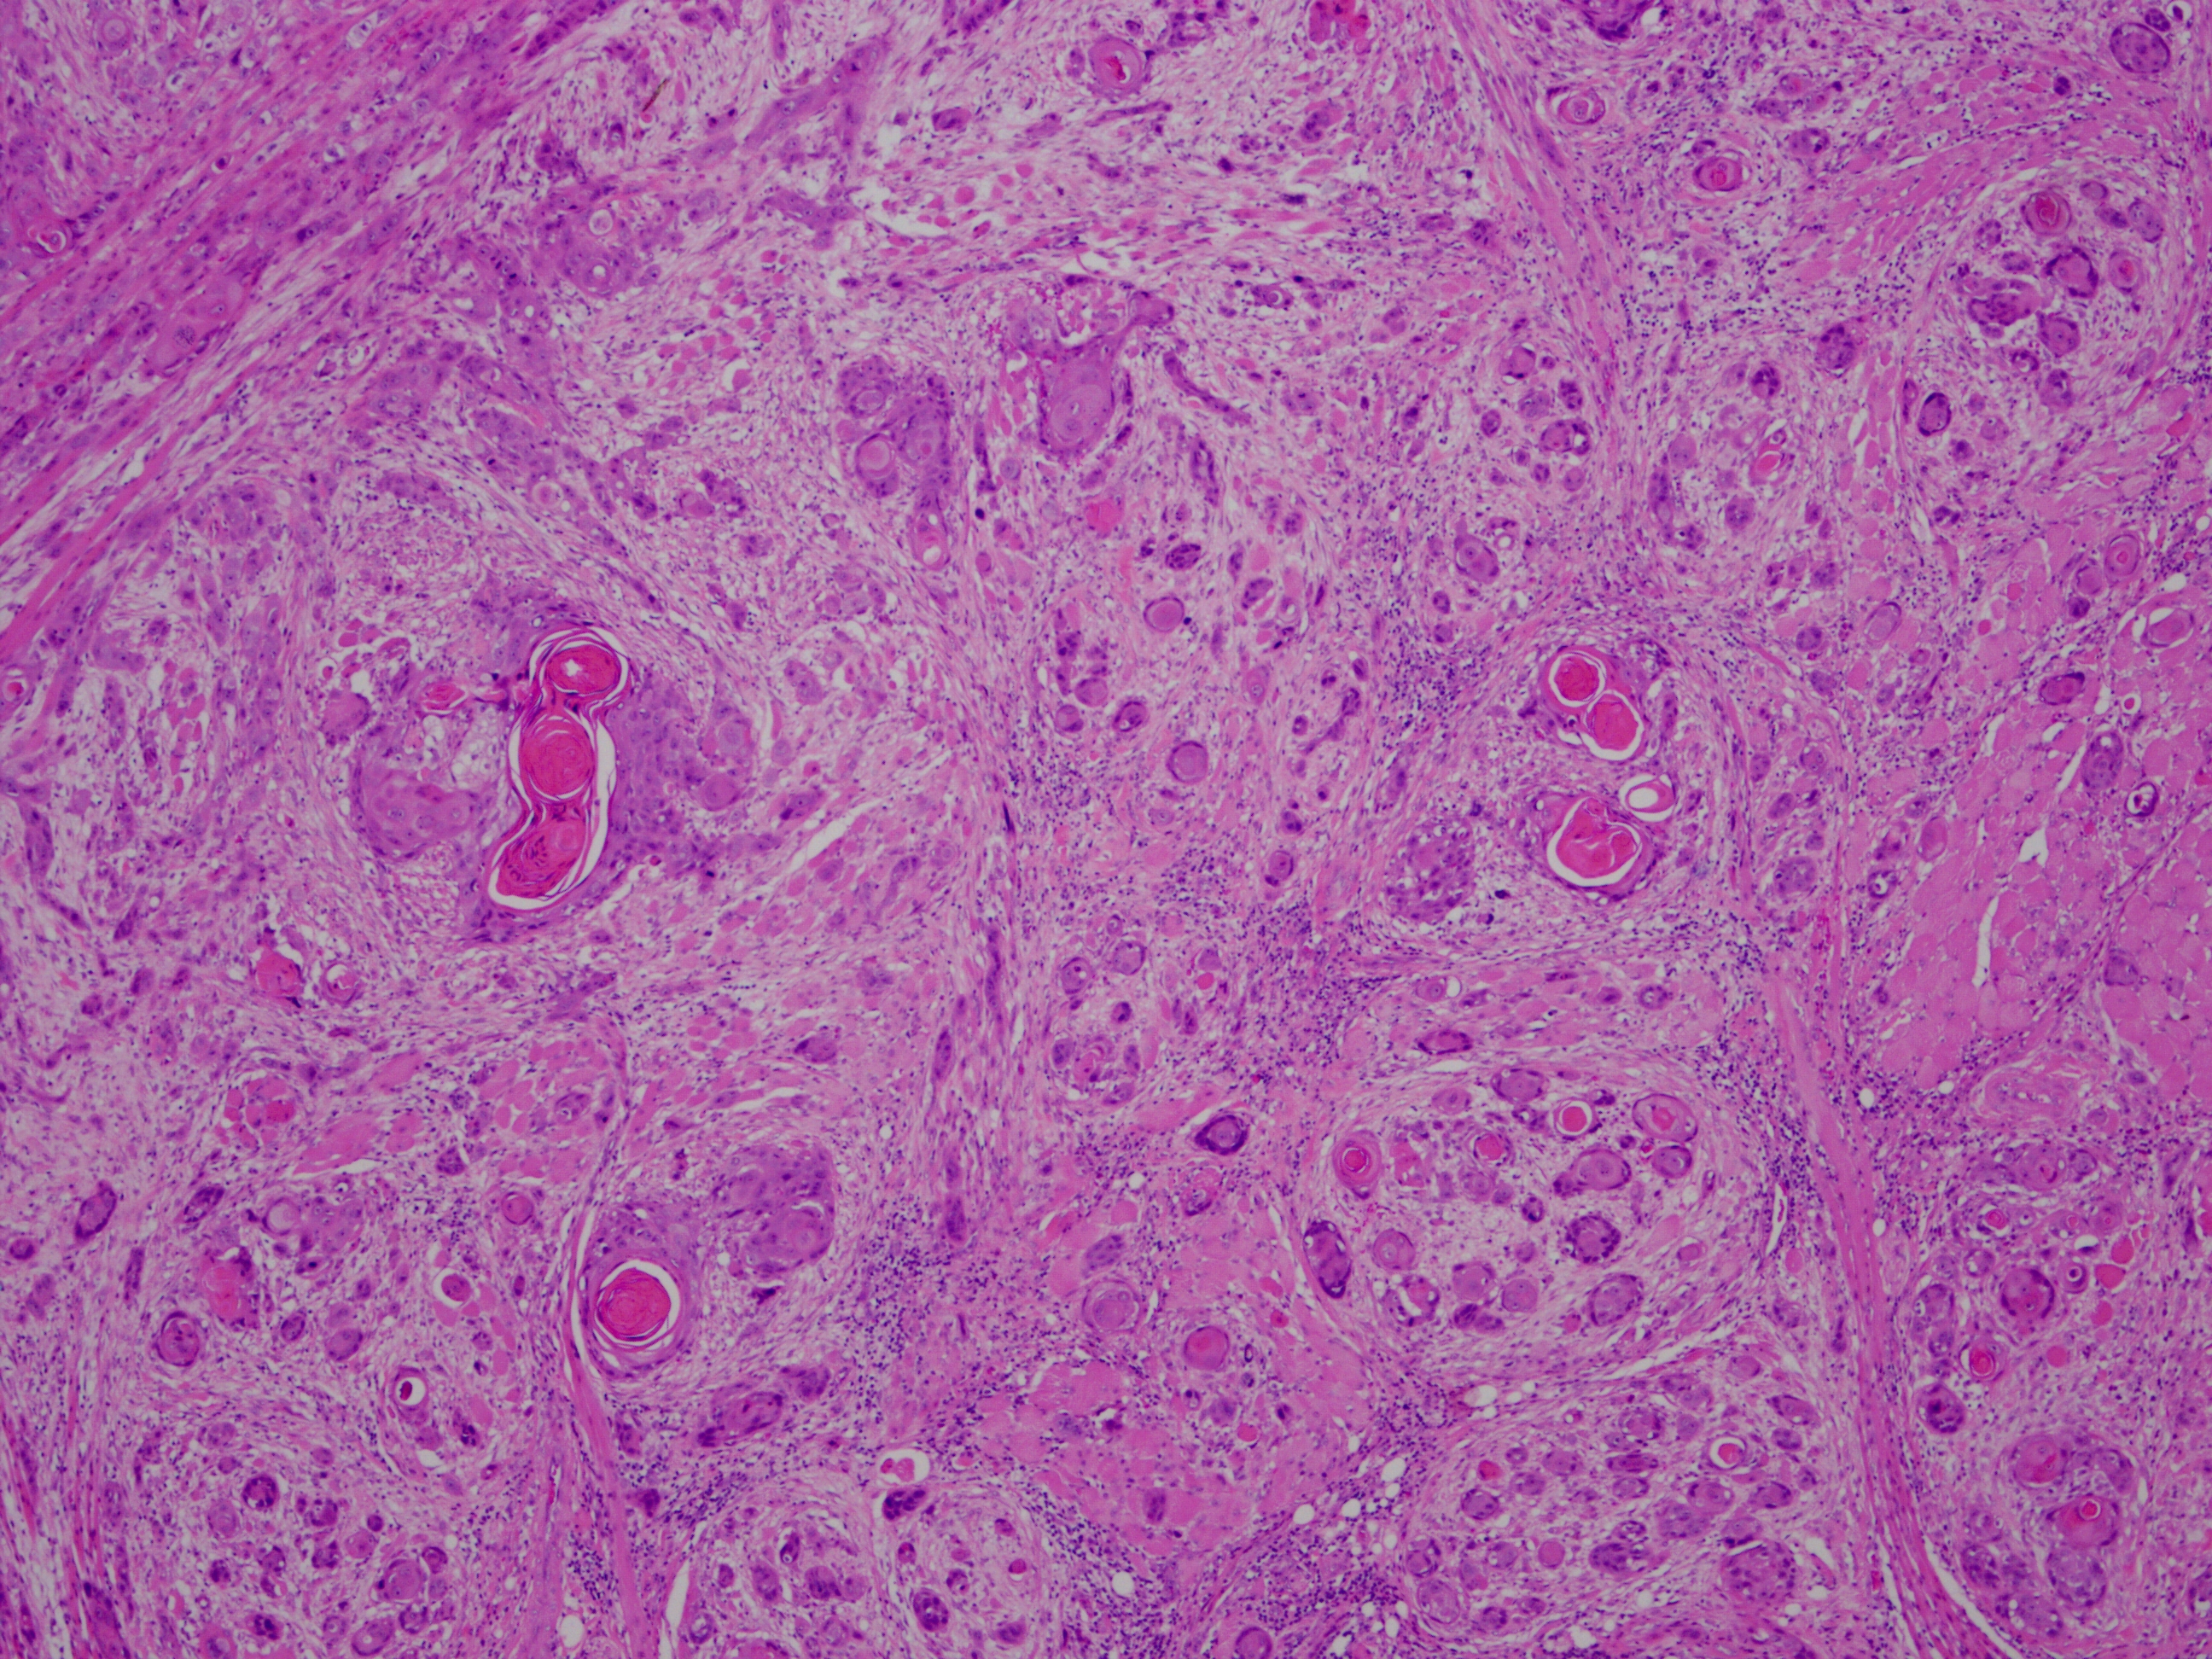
View 1: original magnification ×40.
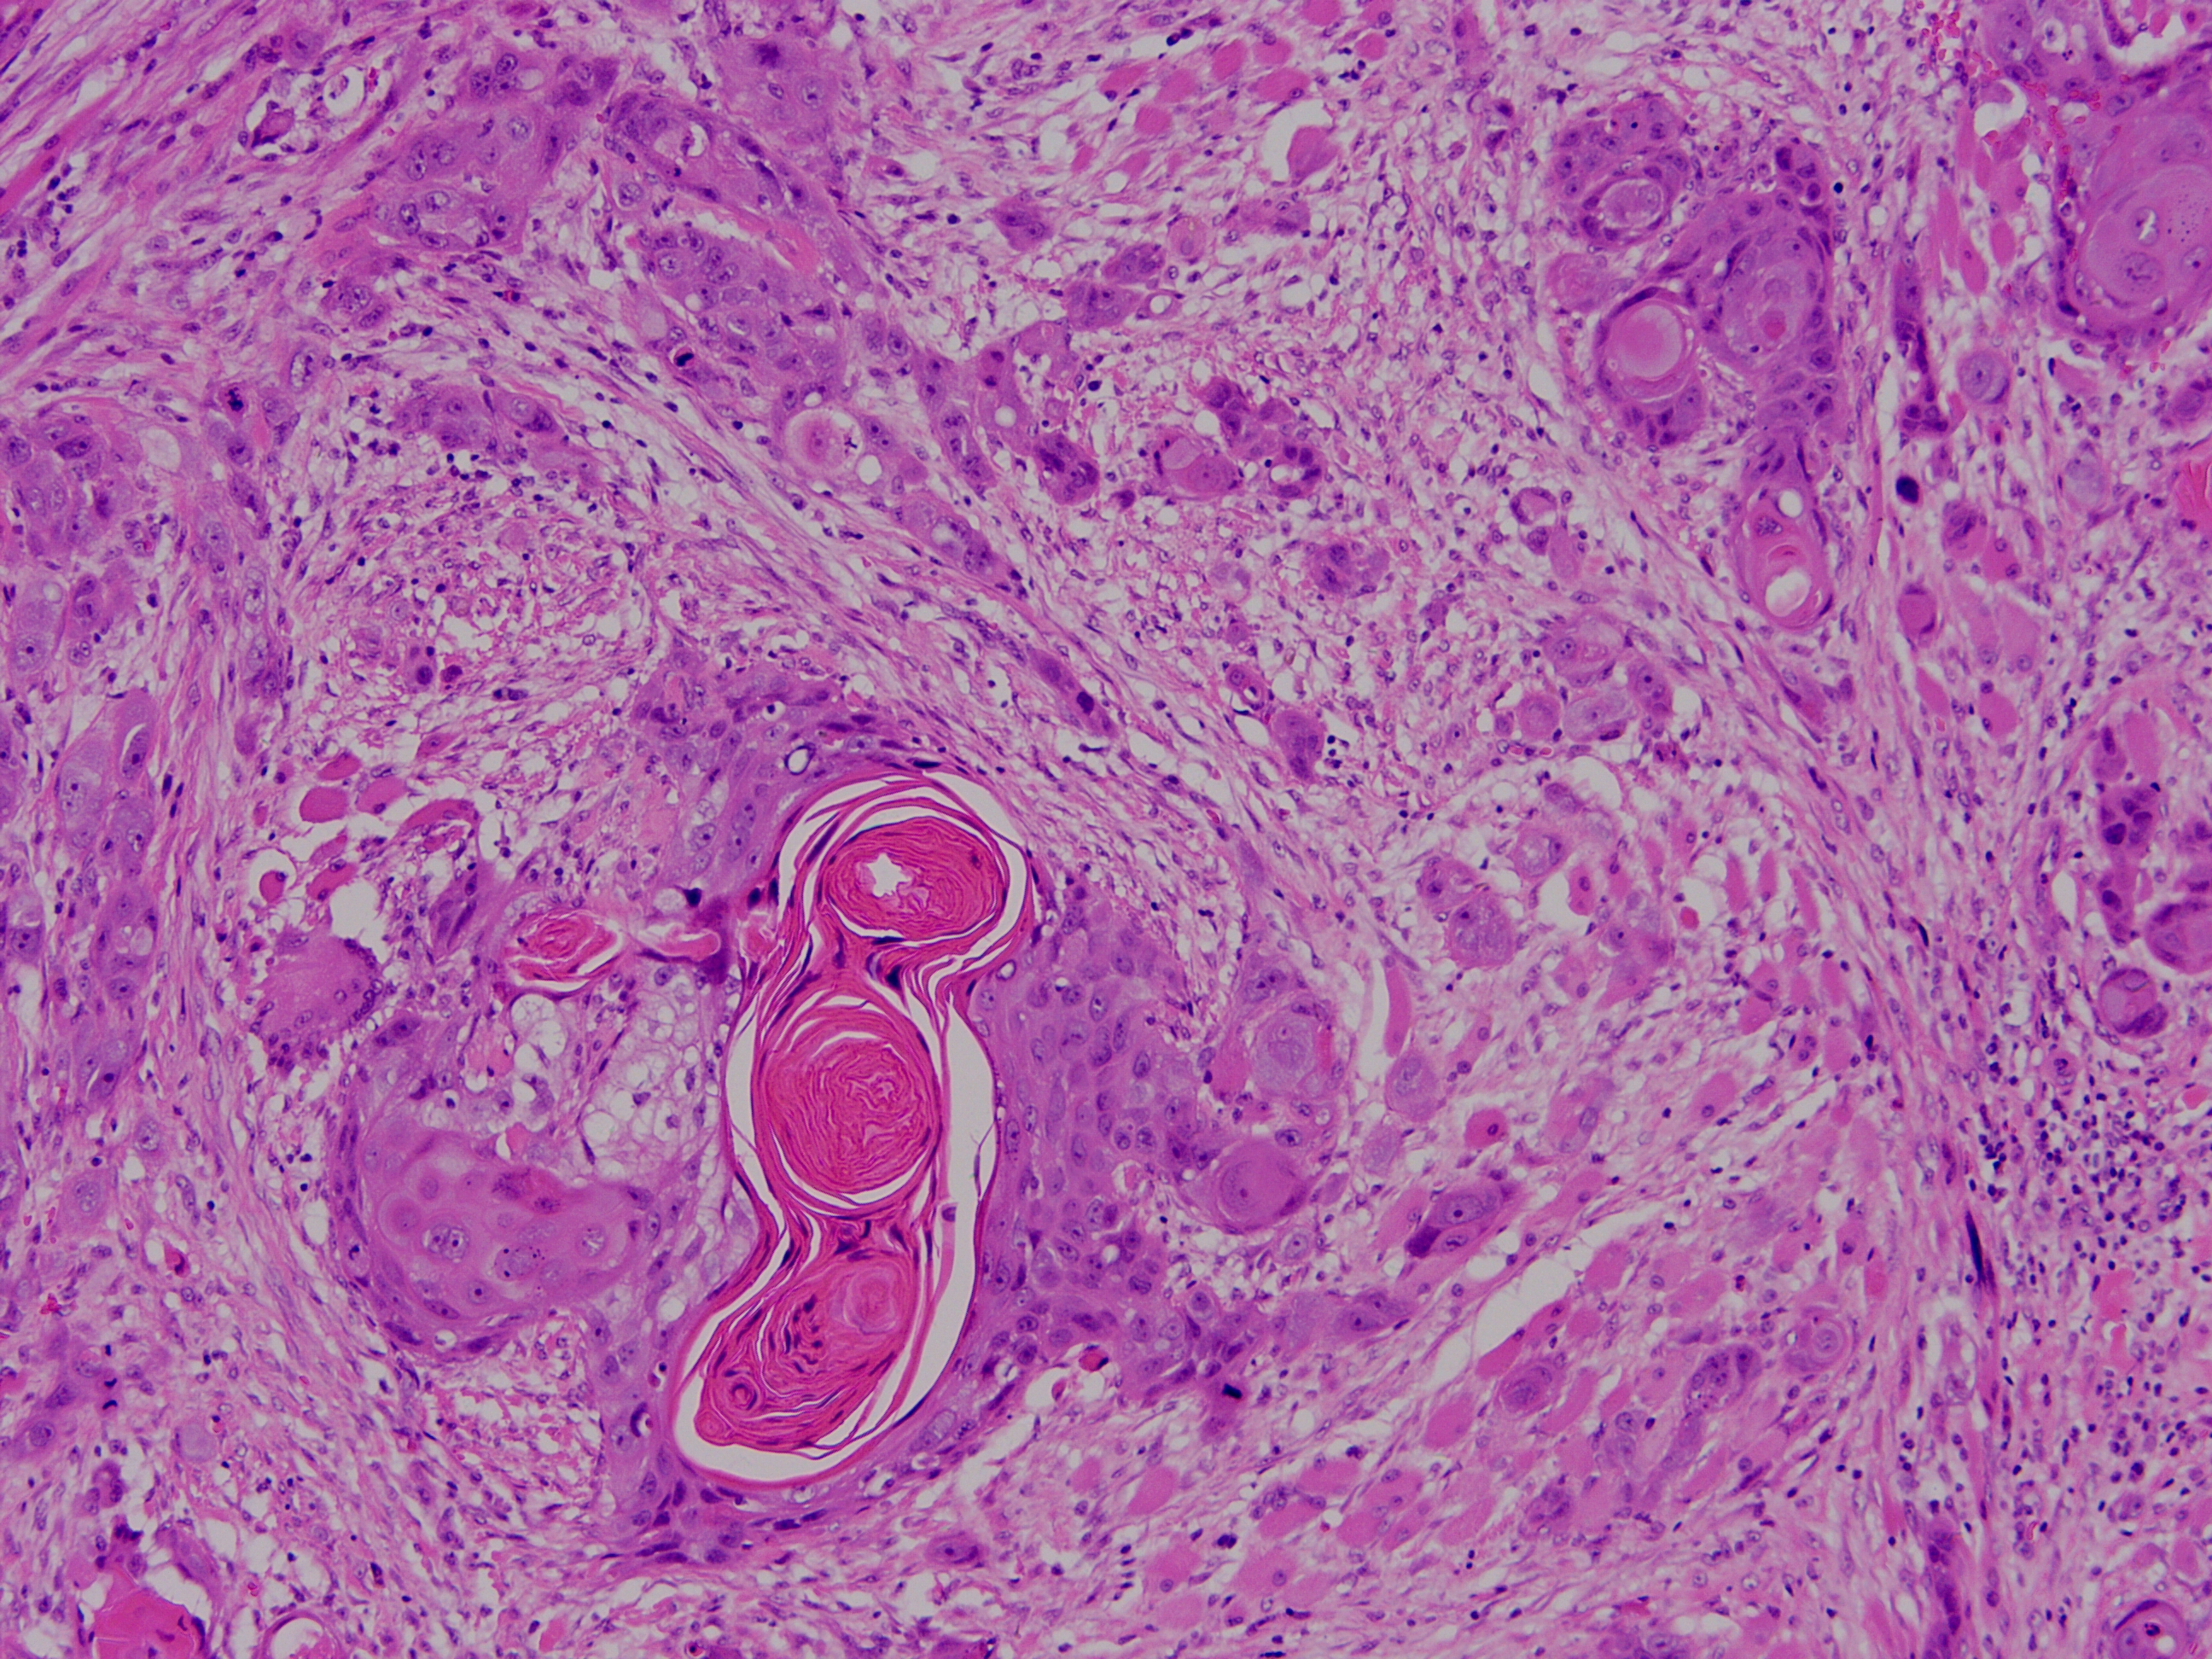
View 2: original magnification ×100.
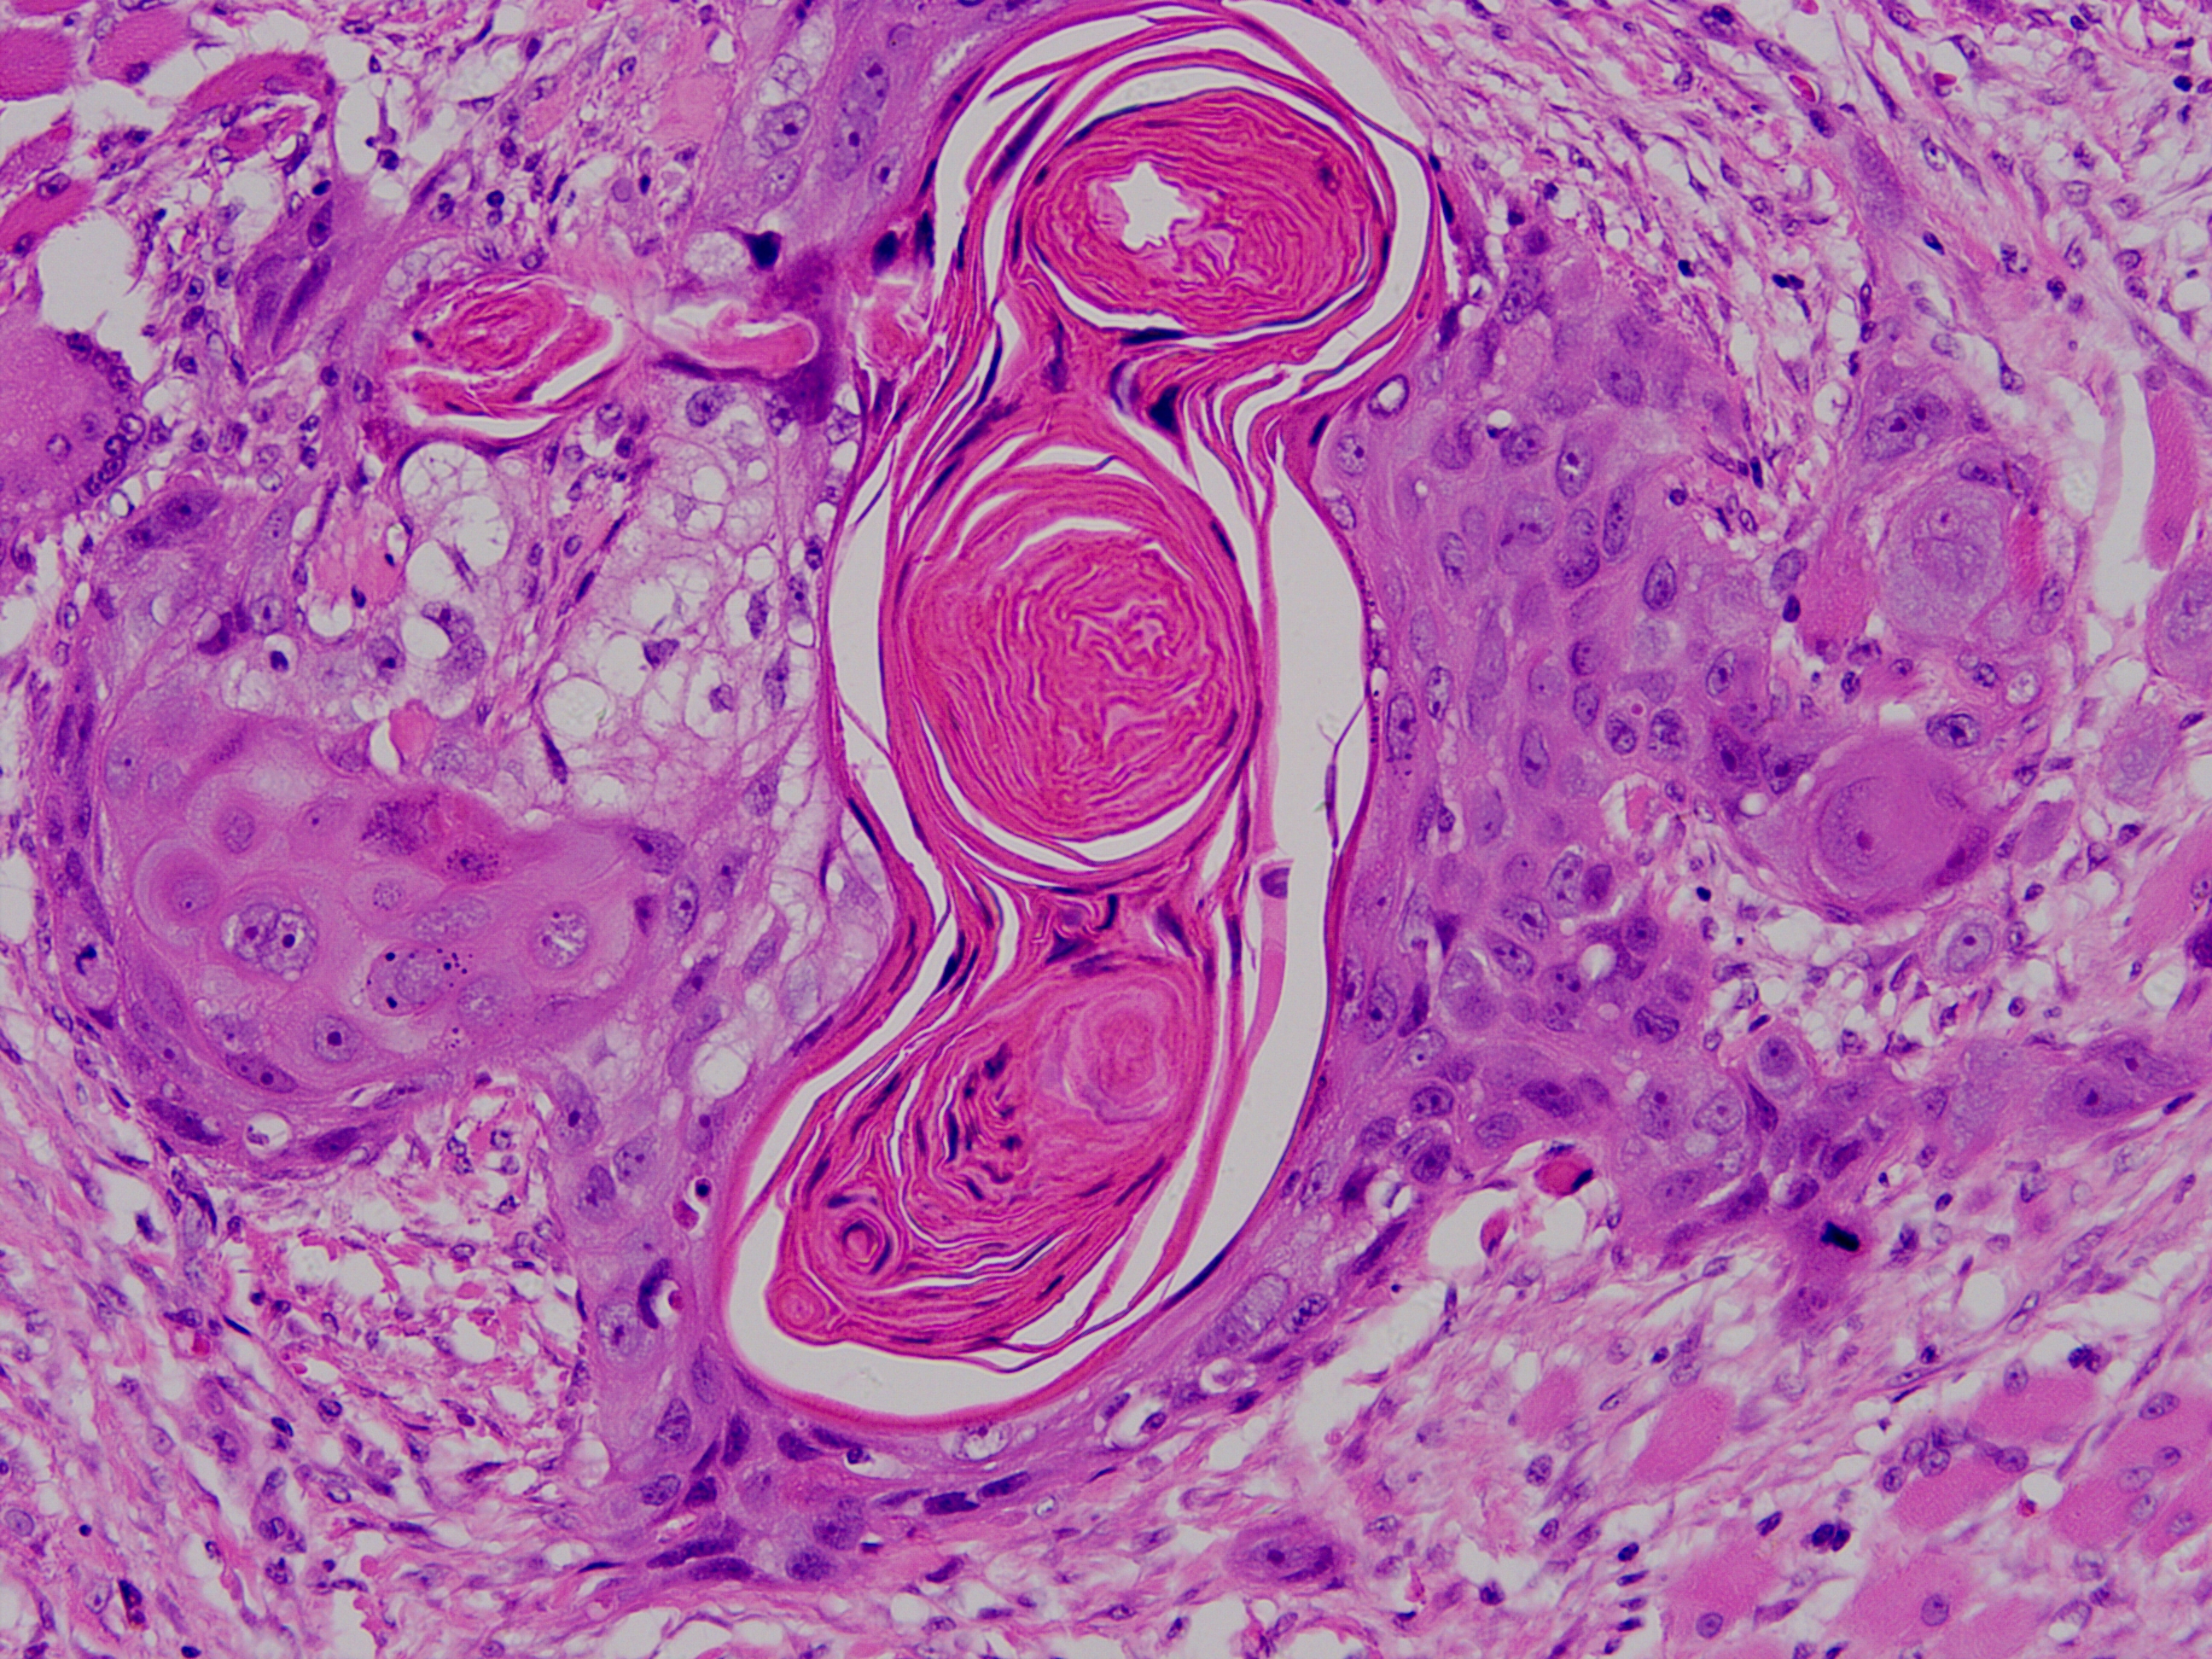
View 3: original magnification ×200.
Histology of a lesion of the tongue (H&E). The pathologist photographed the central part of the tumor.
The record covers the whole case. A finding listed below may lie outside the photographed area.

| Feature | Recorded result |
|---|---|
| Diagnosis | squamous cell carcinoma |
| Differentiation | moderately differentiated |
| Intravascular tumor emboli | not recorded |
| Perineural invasion | present |
| Lymph node metastasis | present |
| Resection margin | clear of tumor |